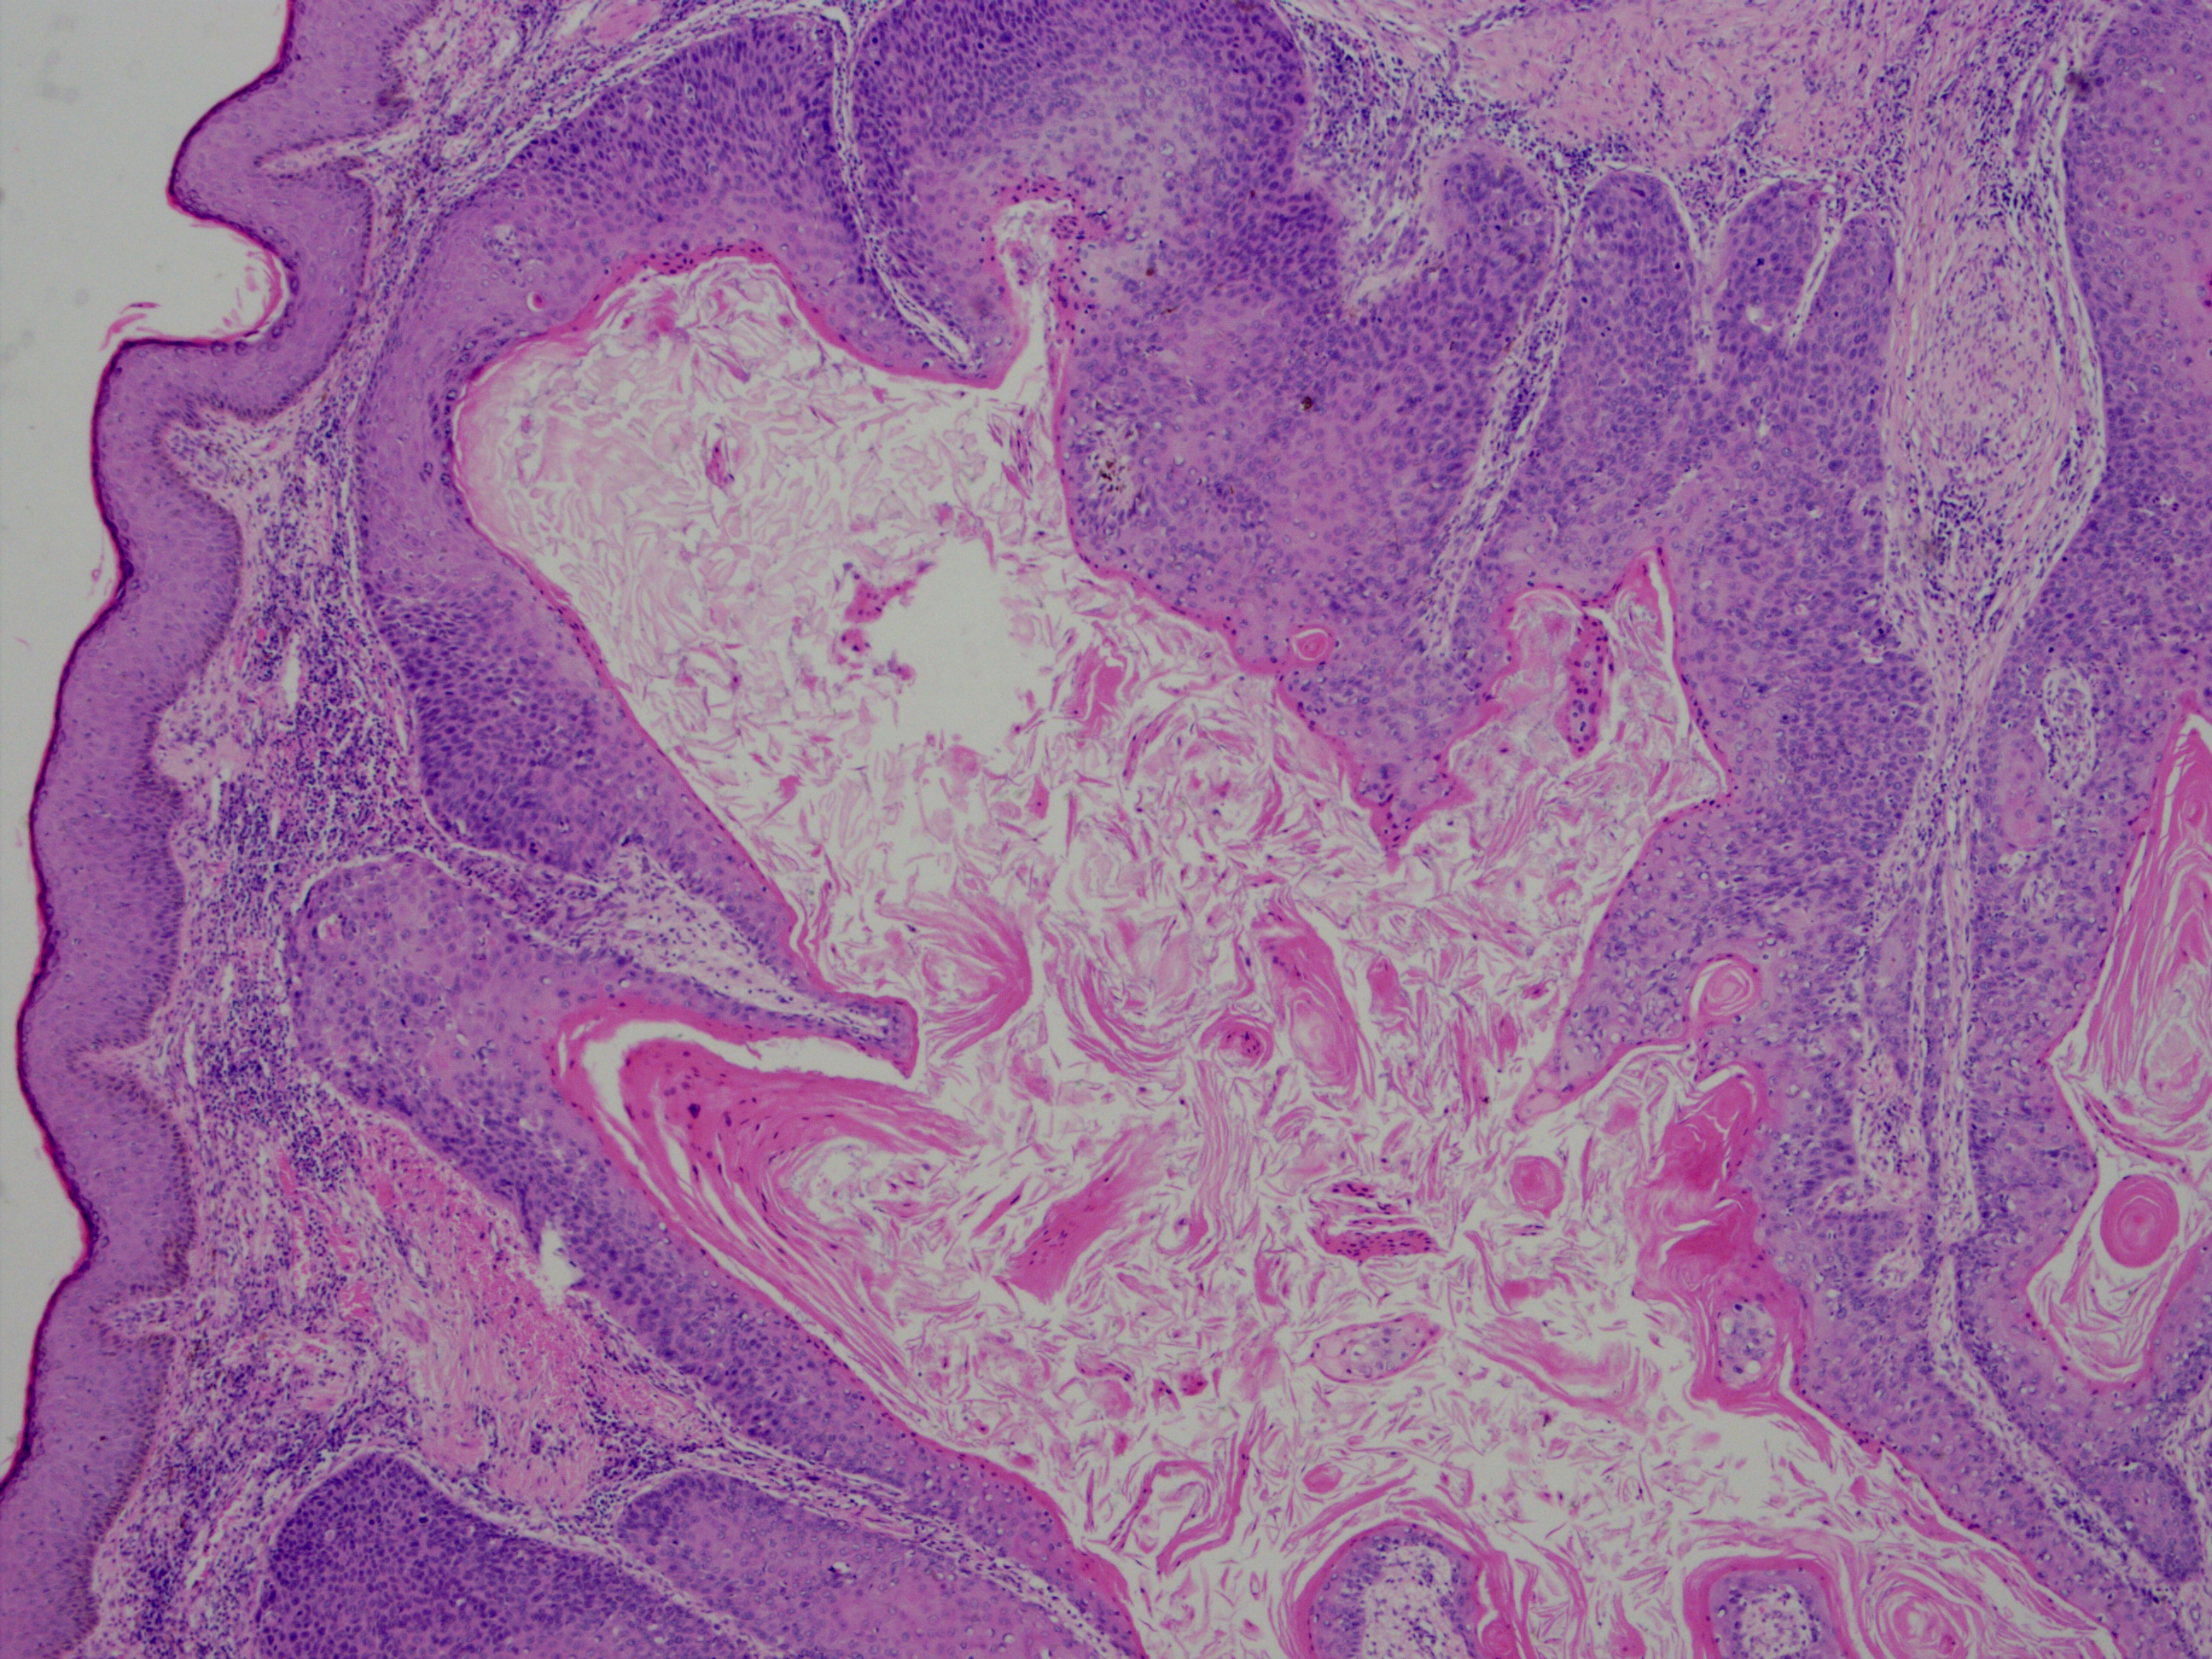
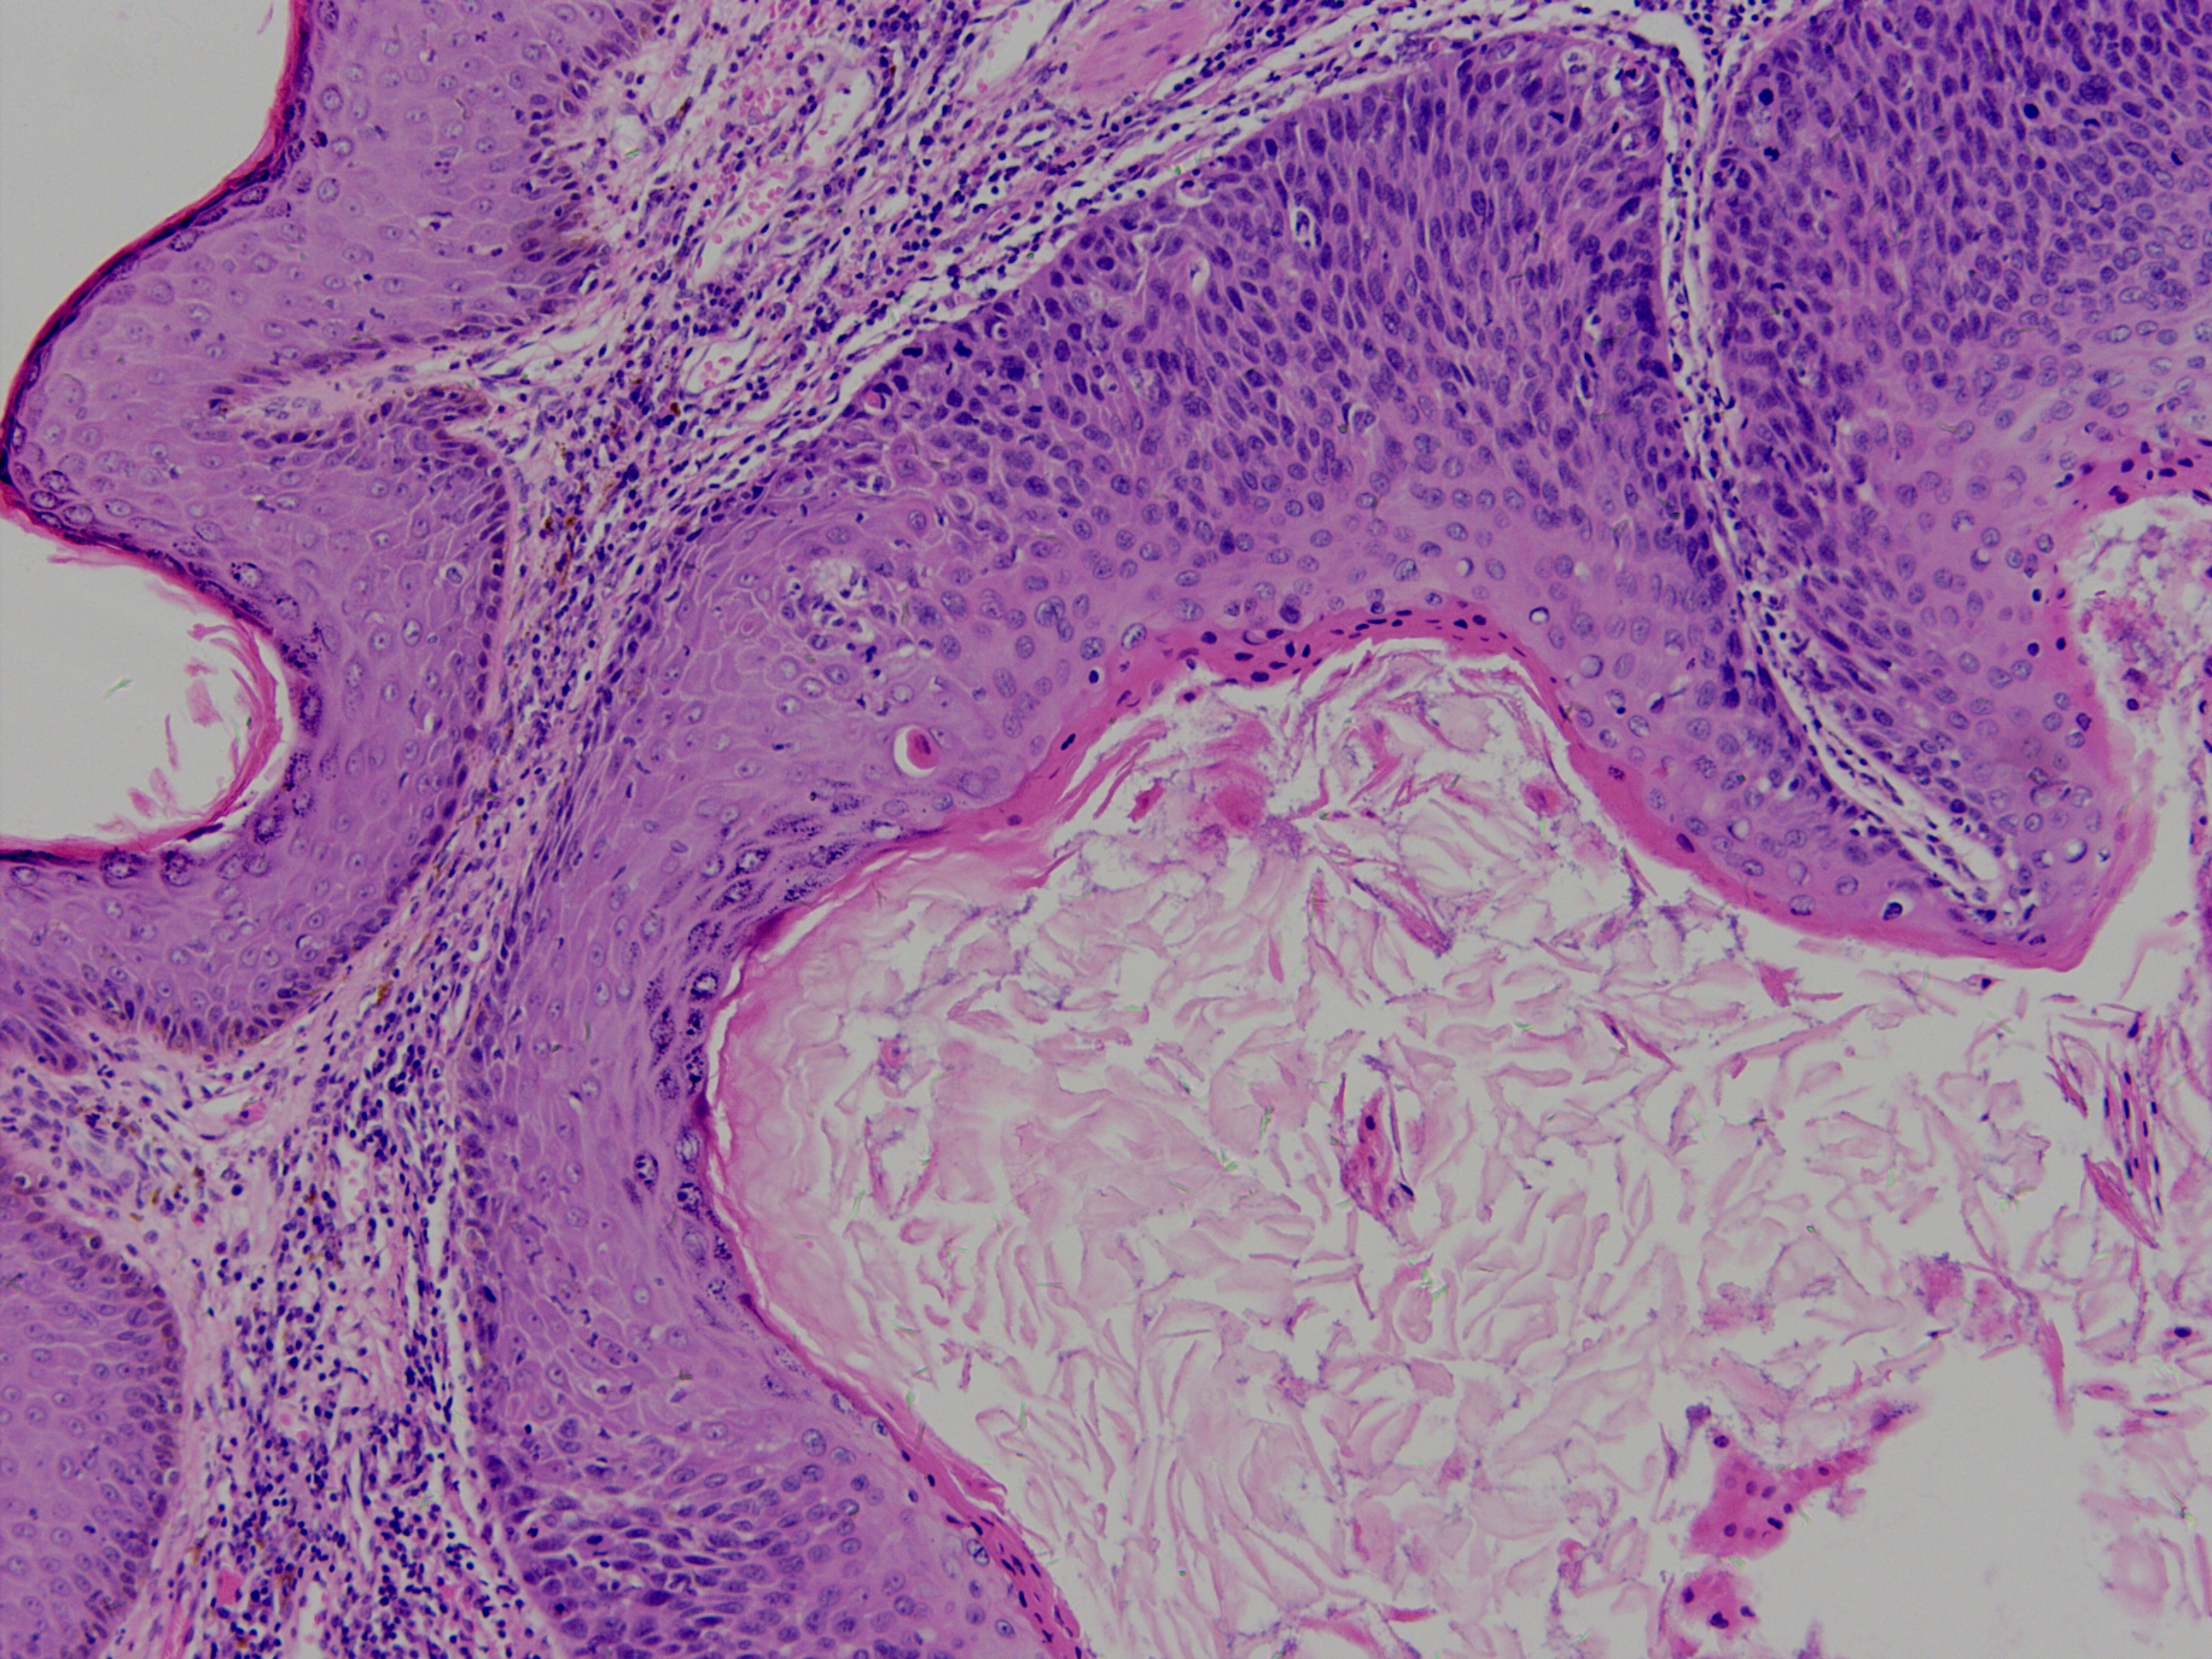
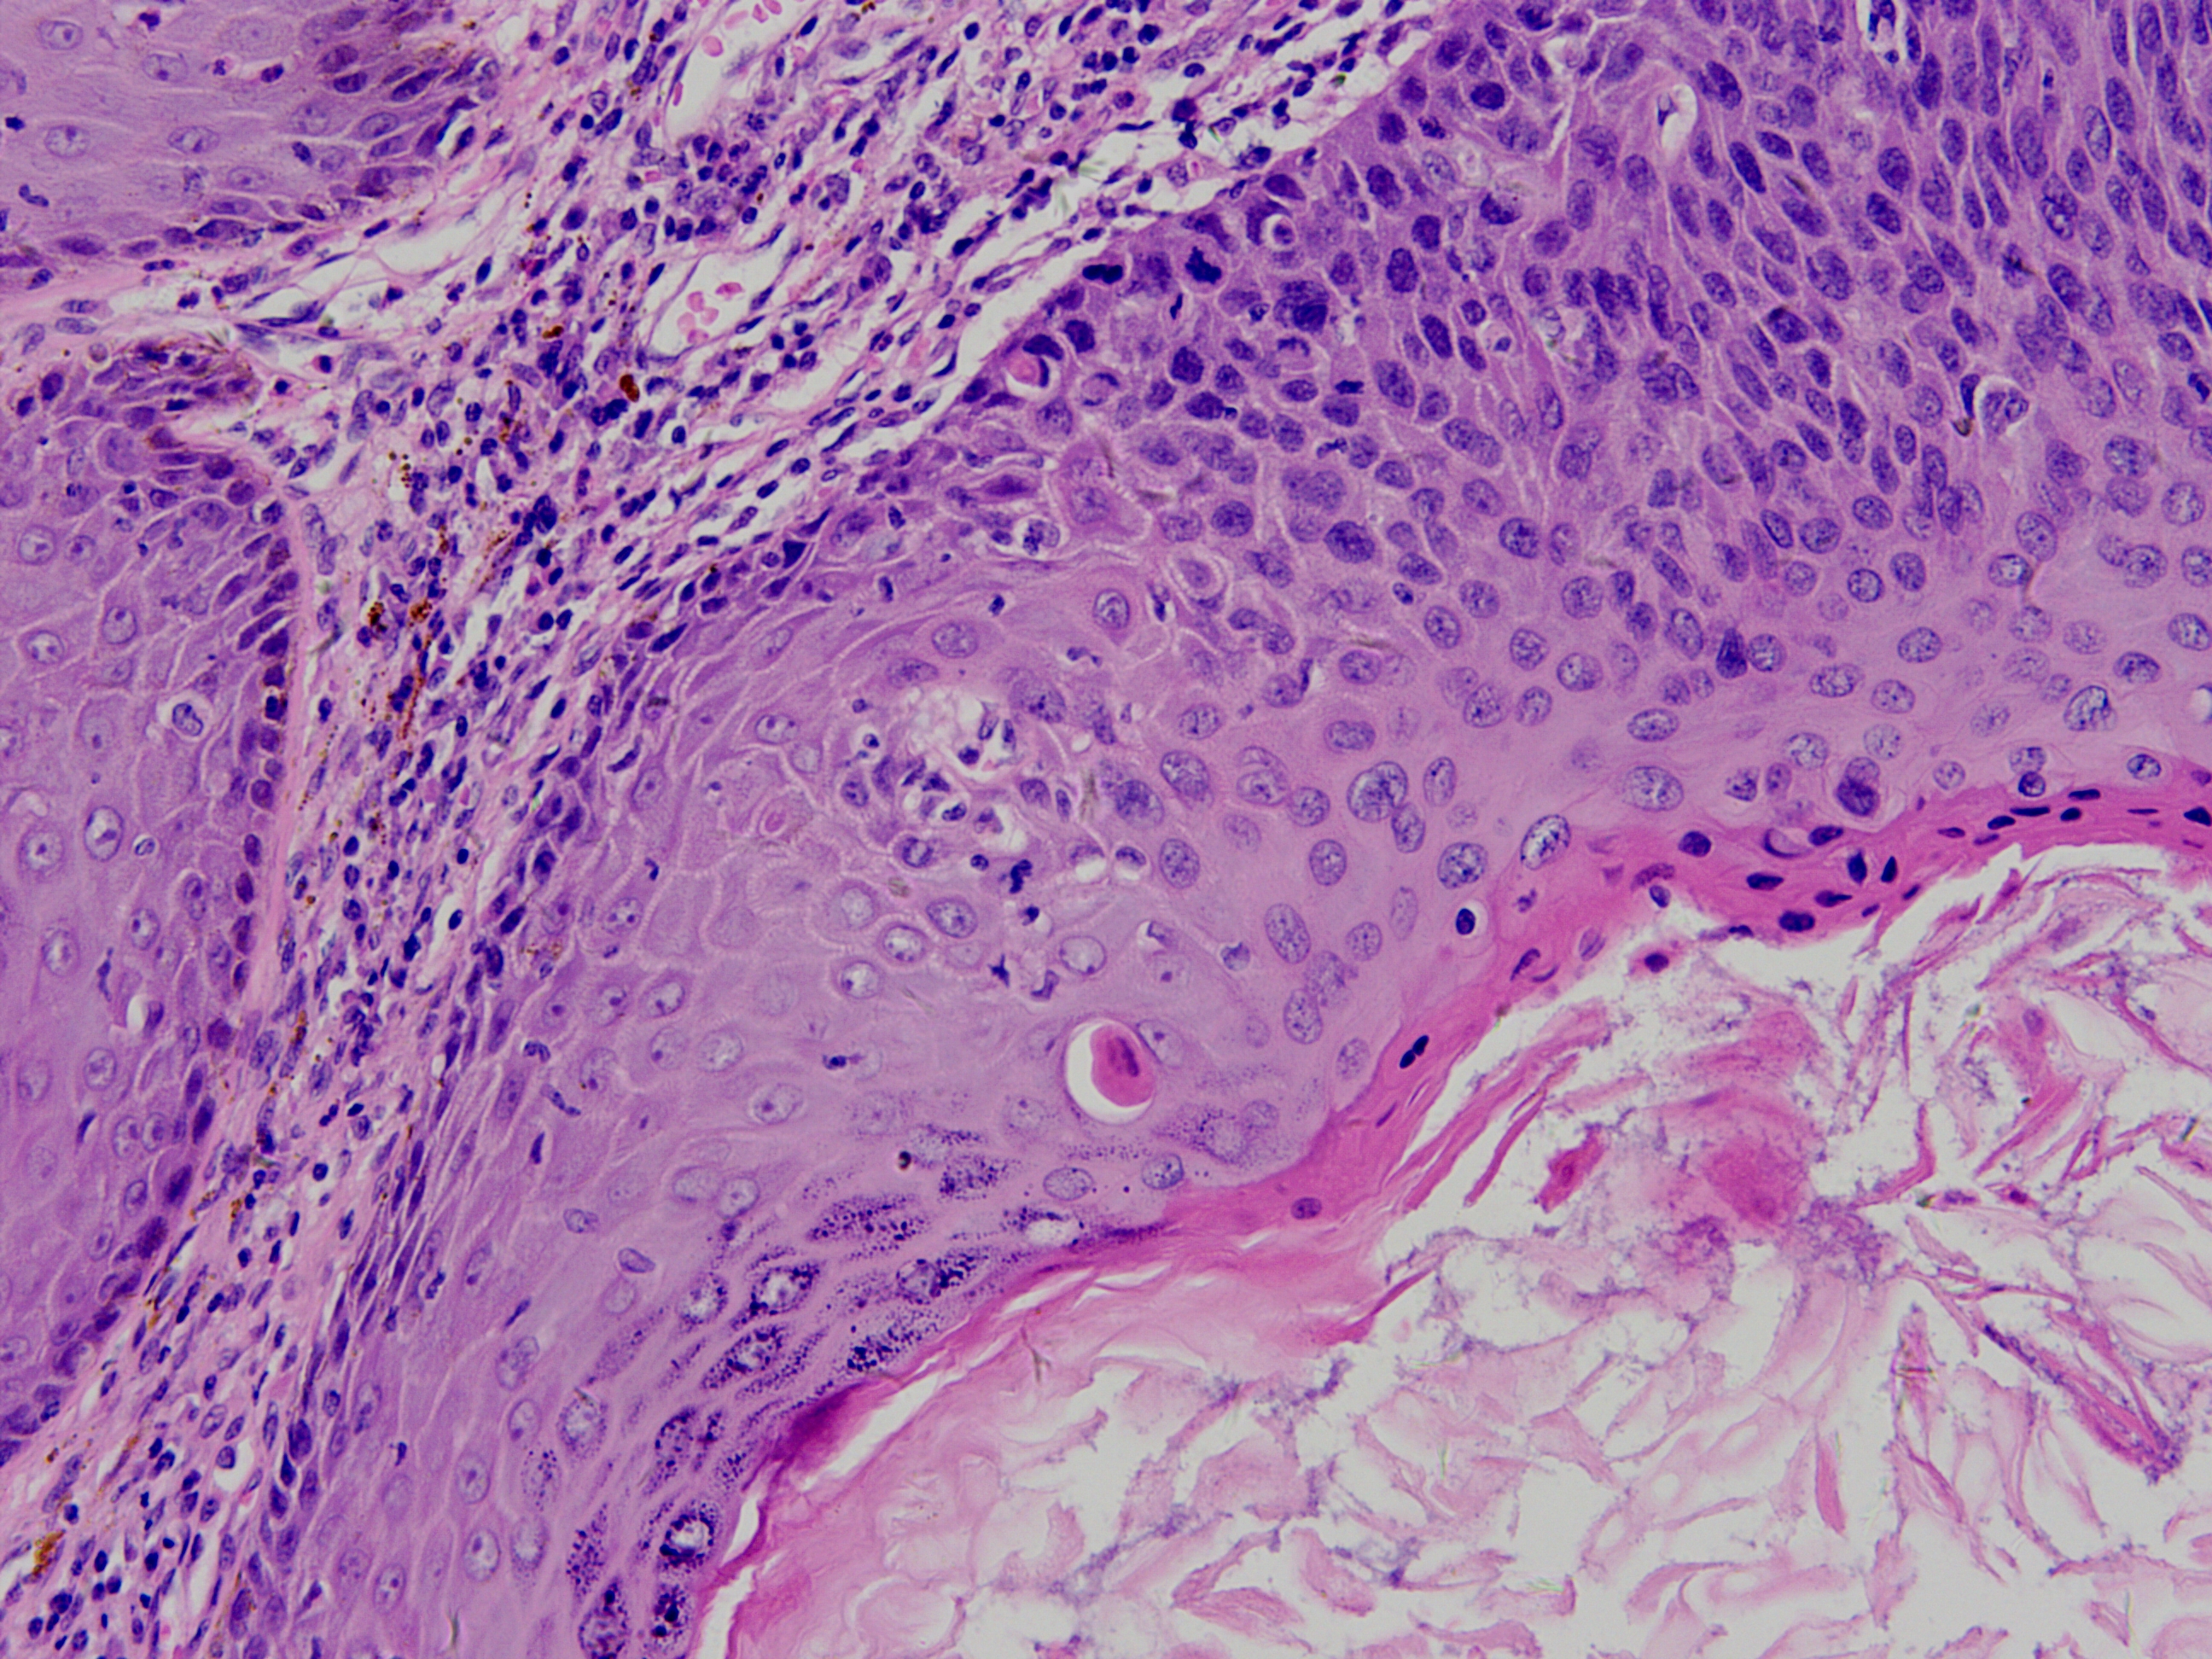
H&E-stained tissue from a patient who had surgery for a lesion of the gingiva or jaw. The photos show the tumor using 4x, 10x and 20x objectives, in that order.
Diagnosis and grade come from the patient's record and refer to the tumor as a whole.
The patient's tumor was reported as oral squamous cell carcinoma, well differentiated.